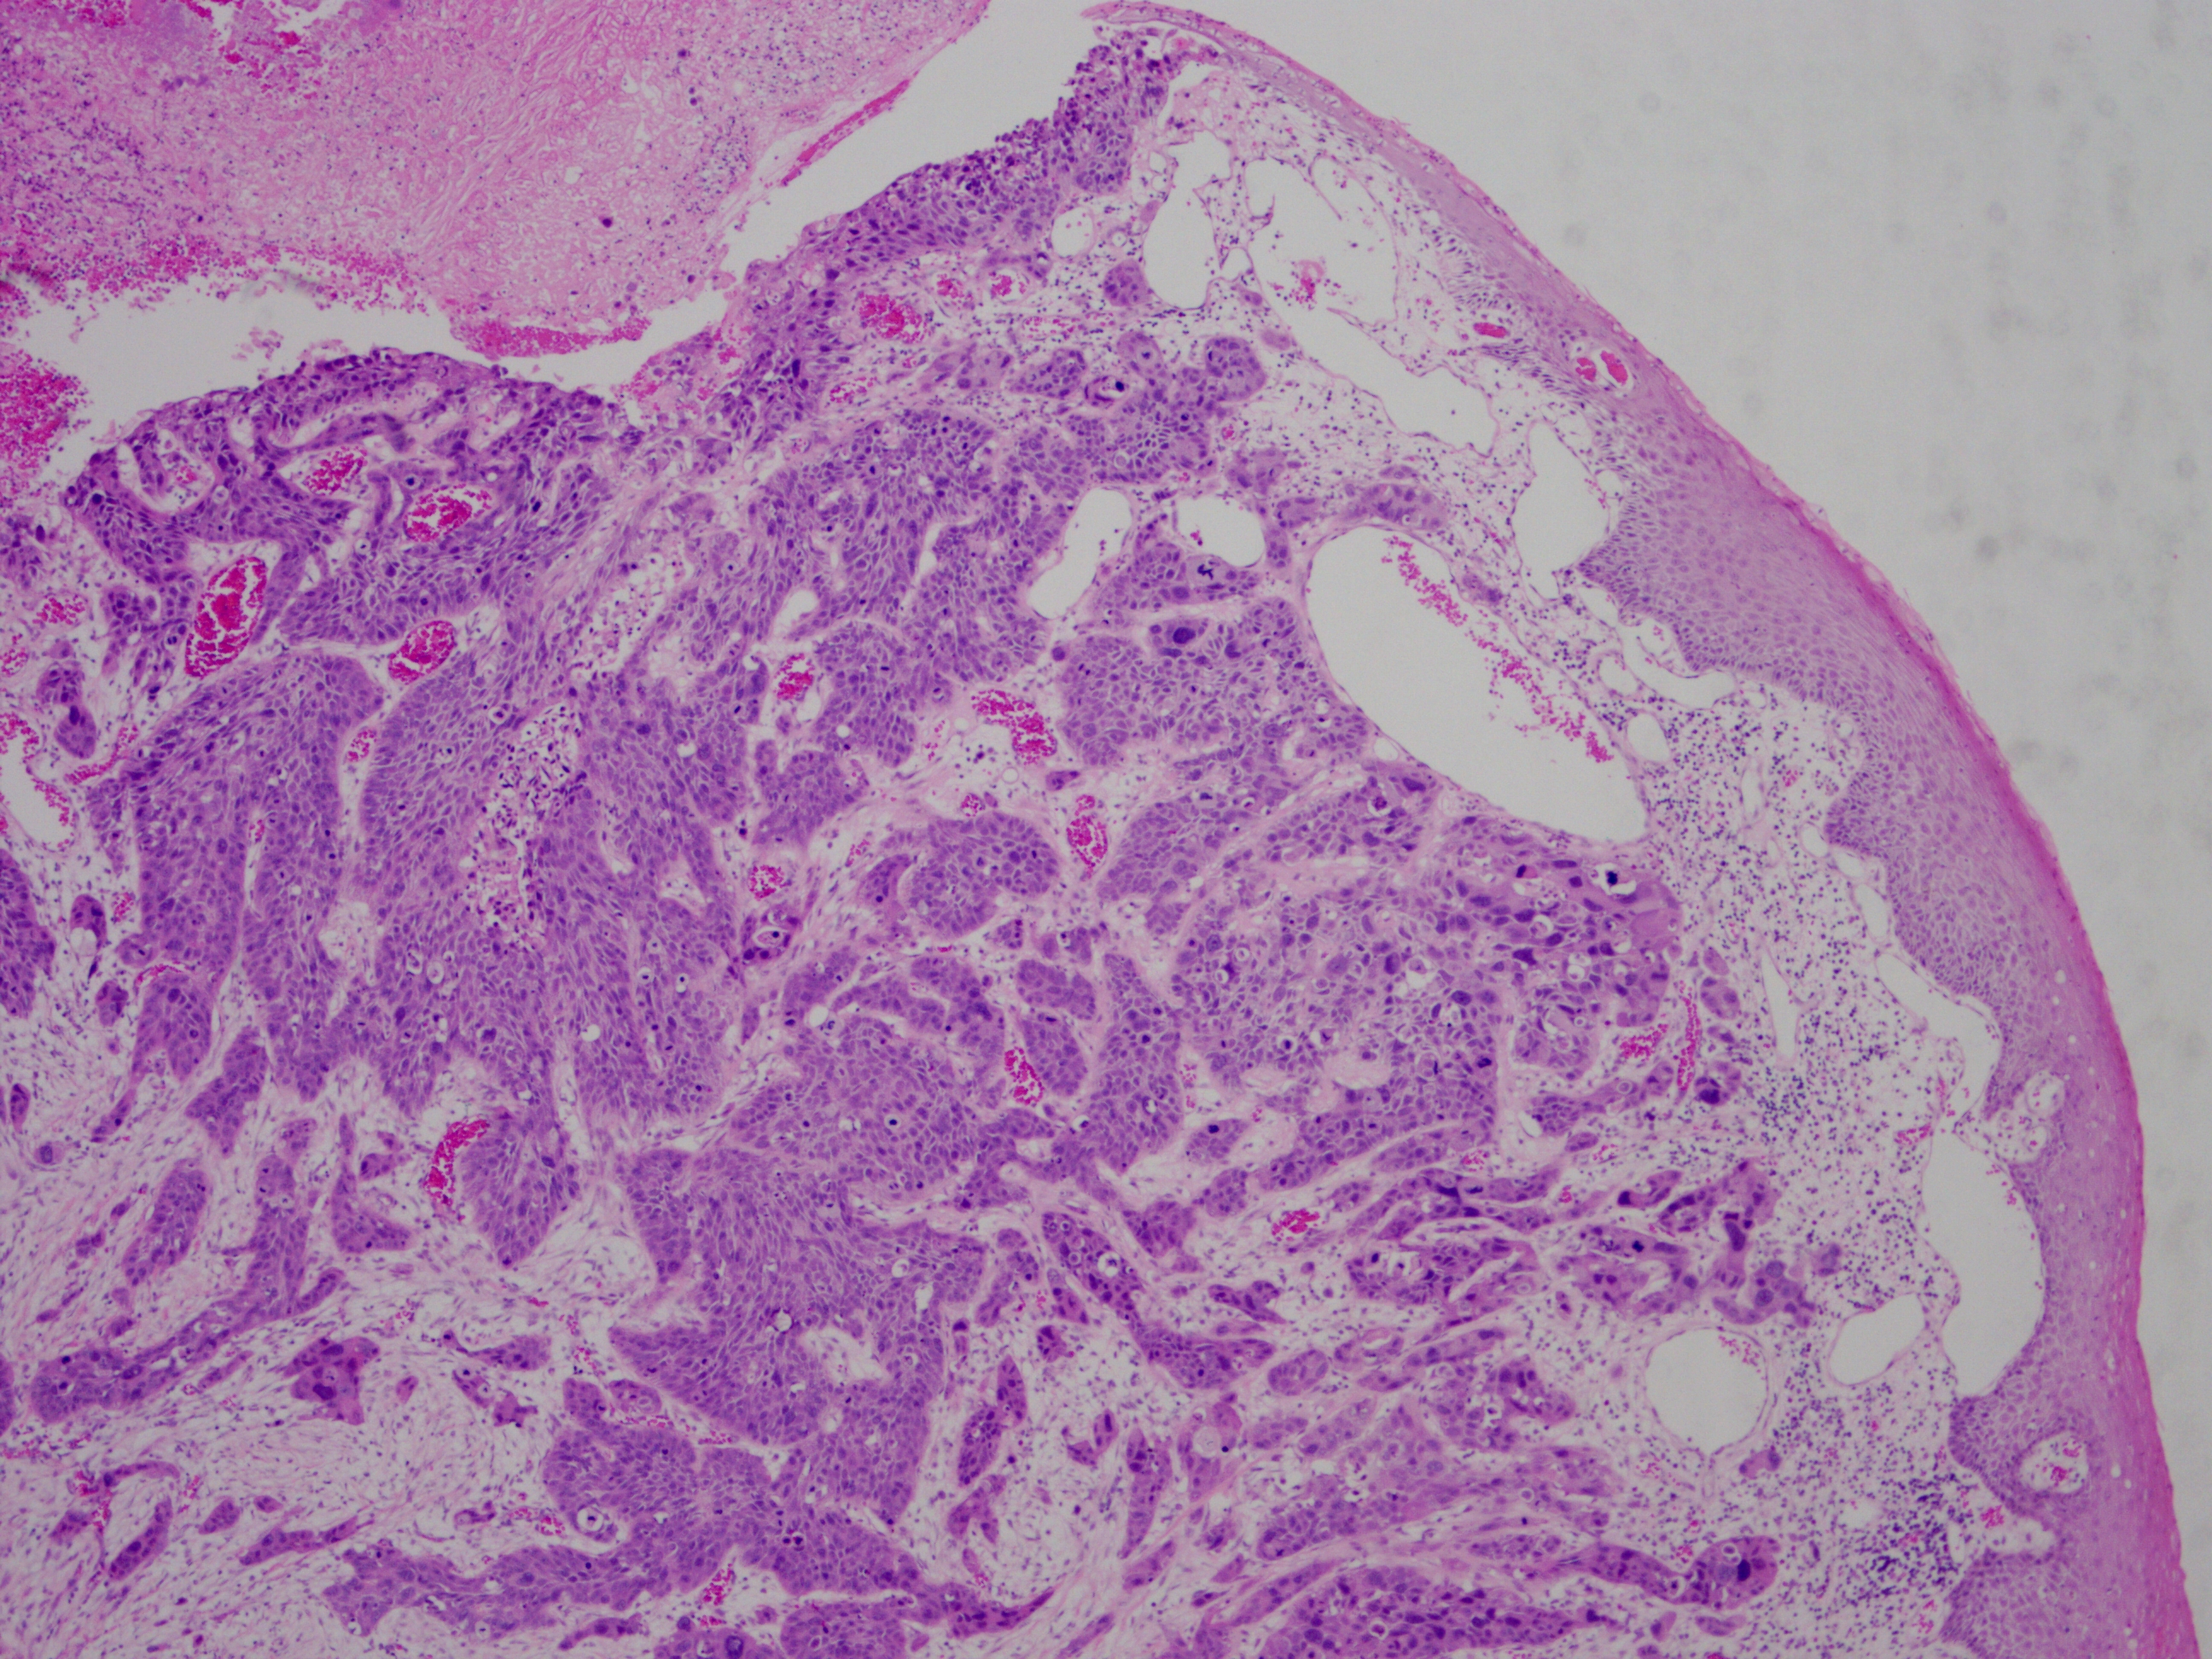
Above: ×40.
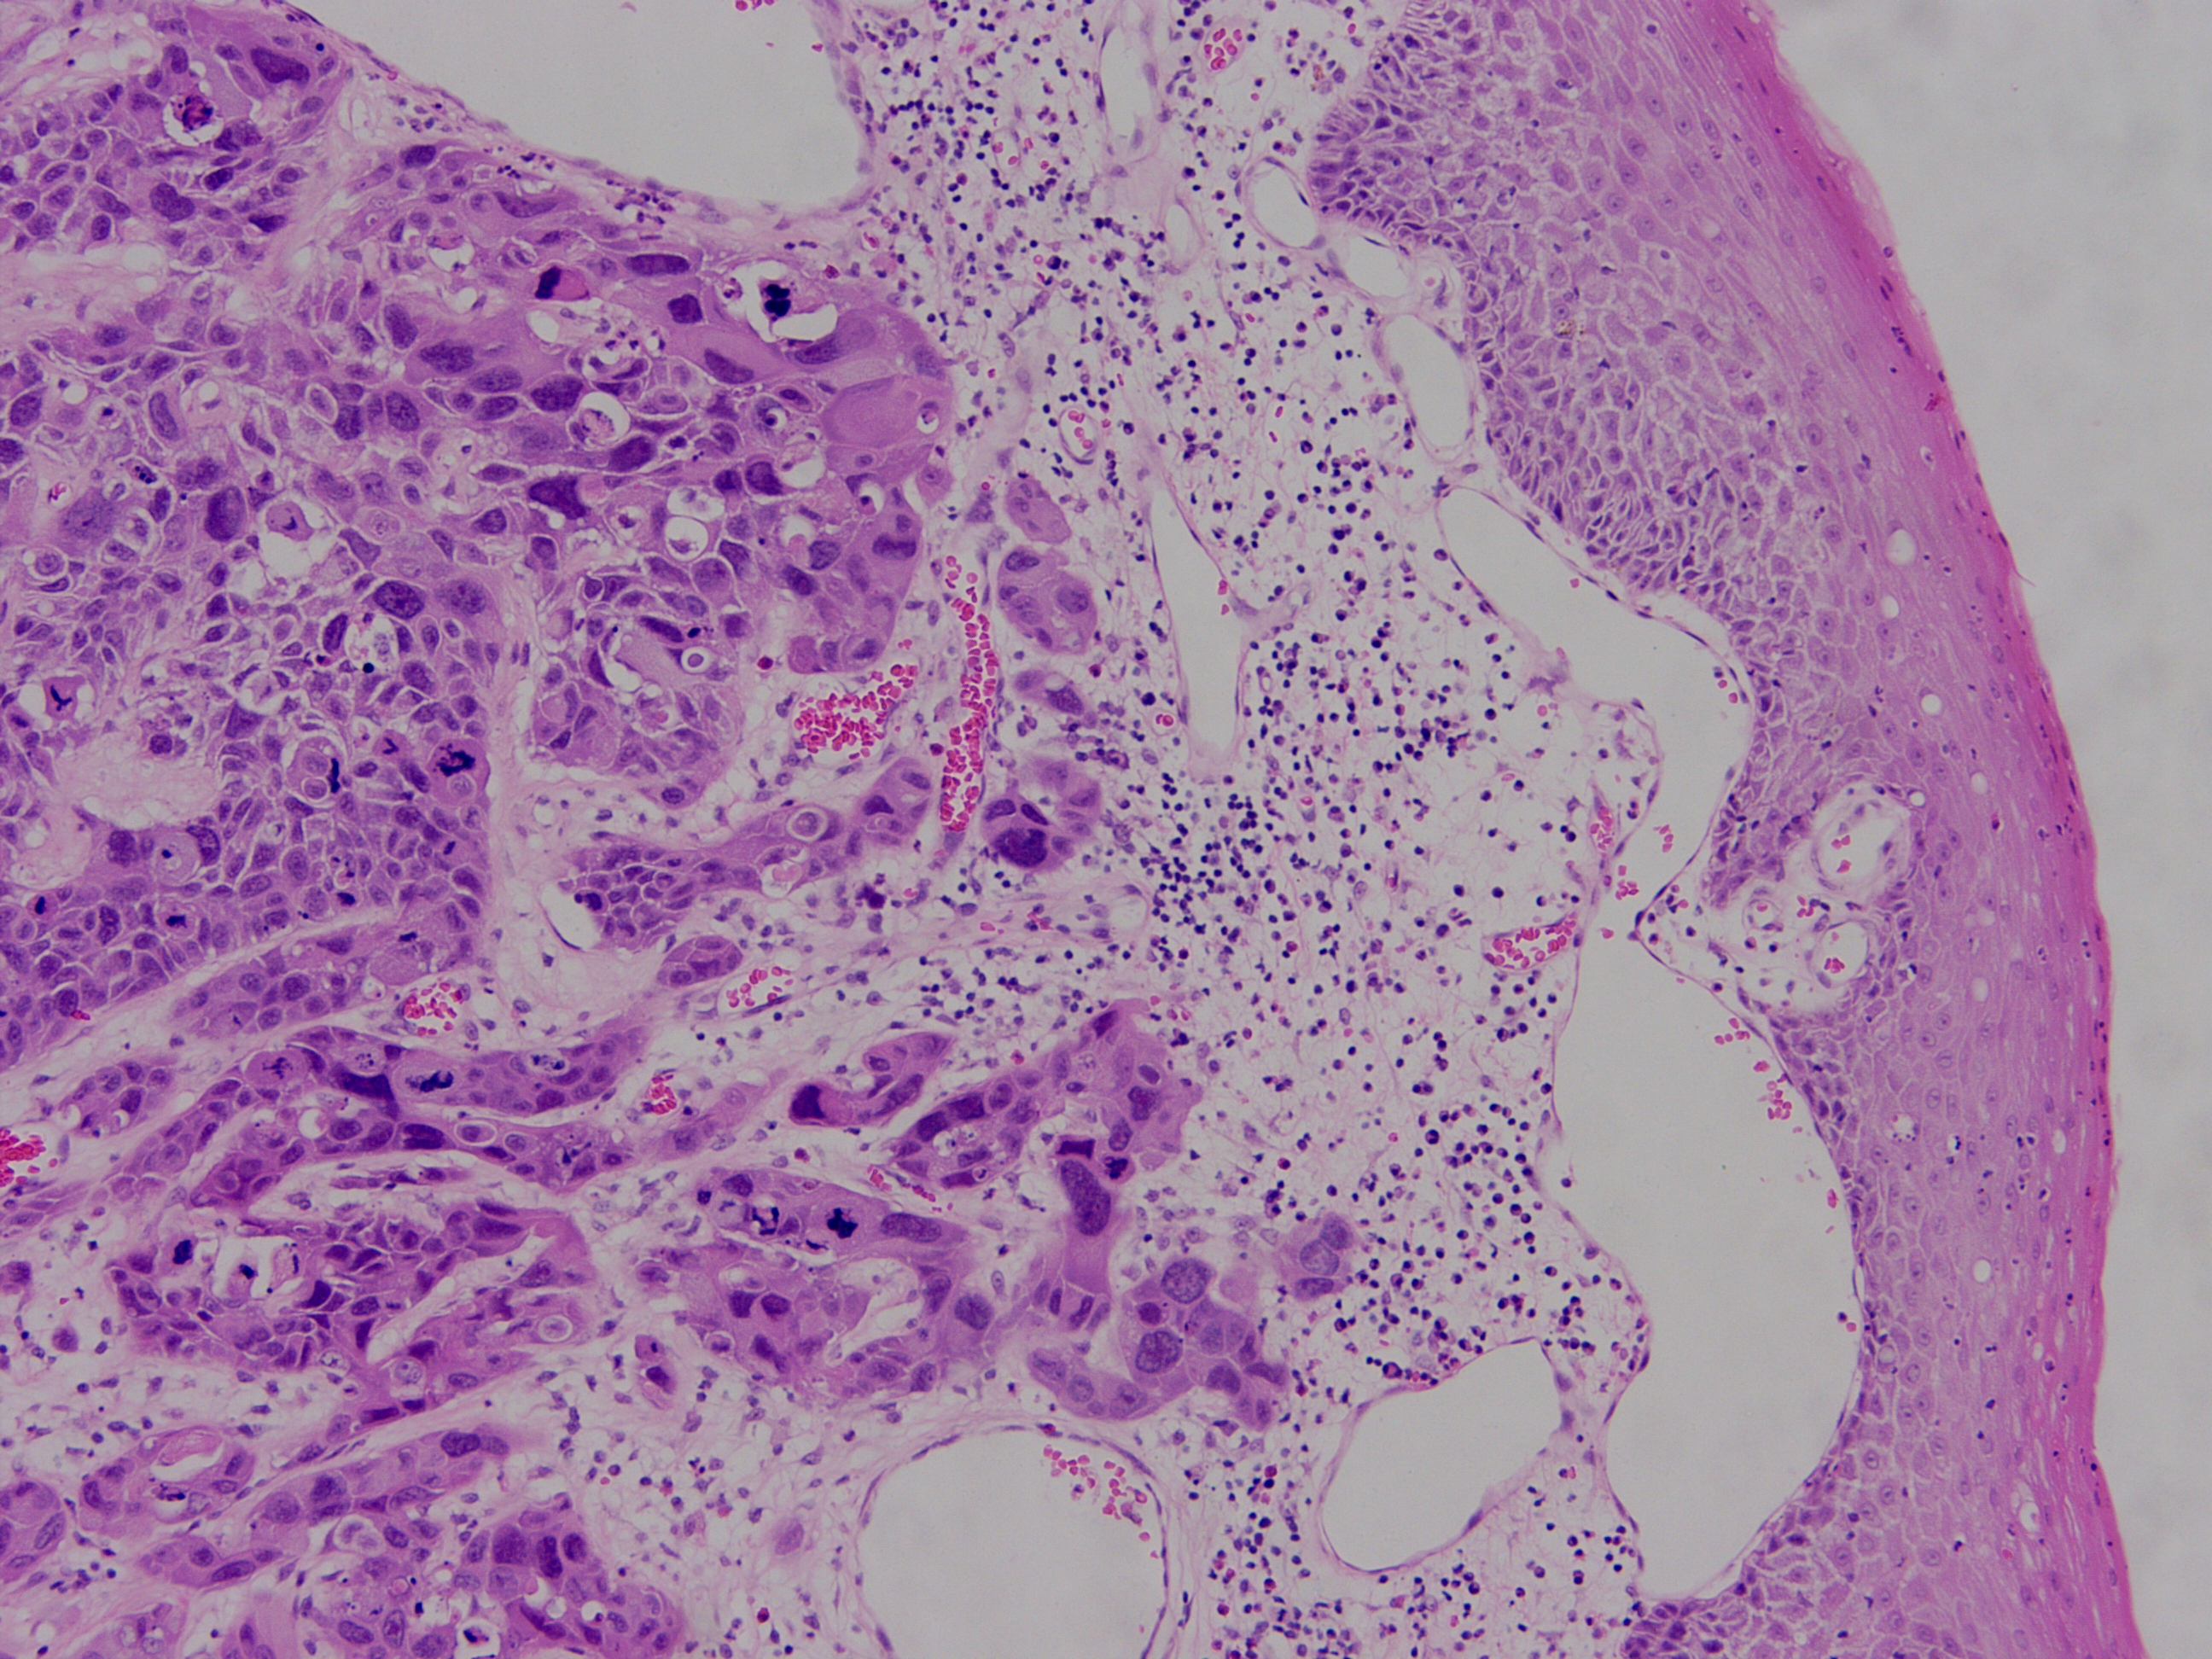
Above: ×100.
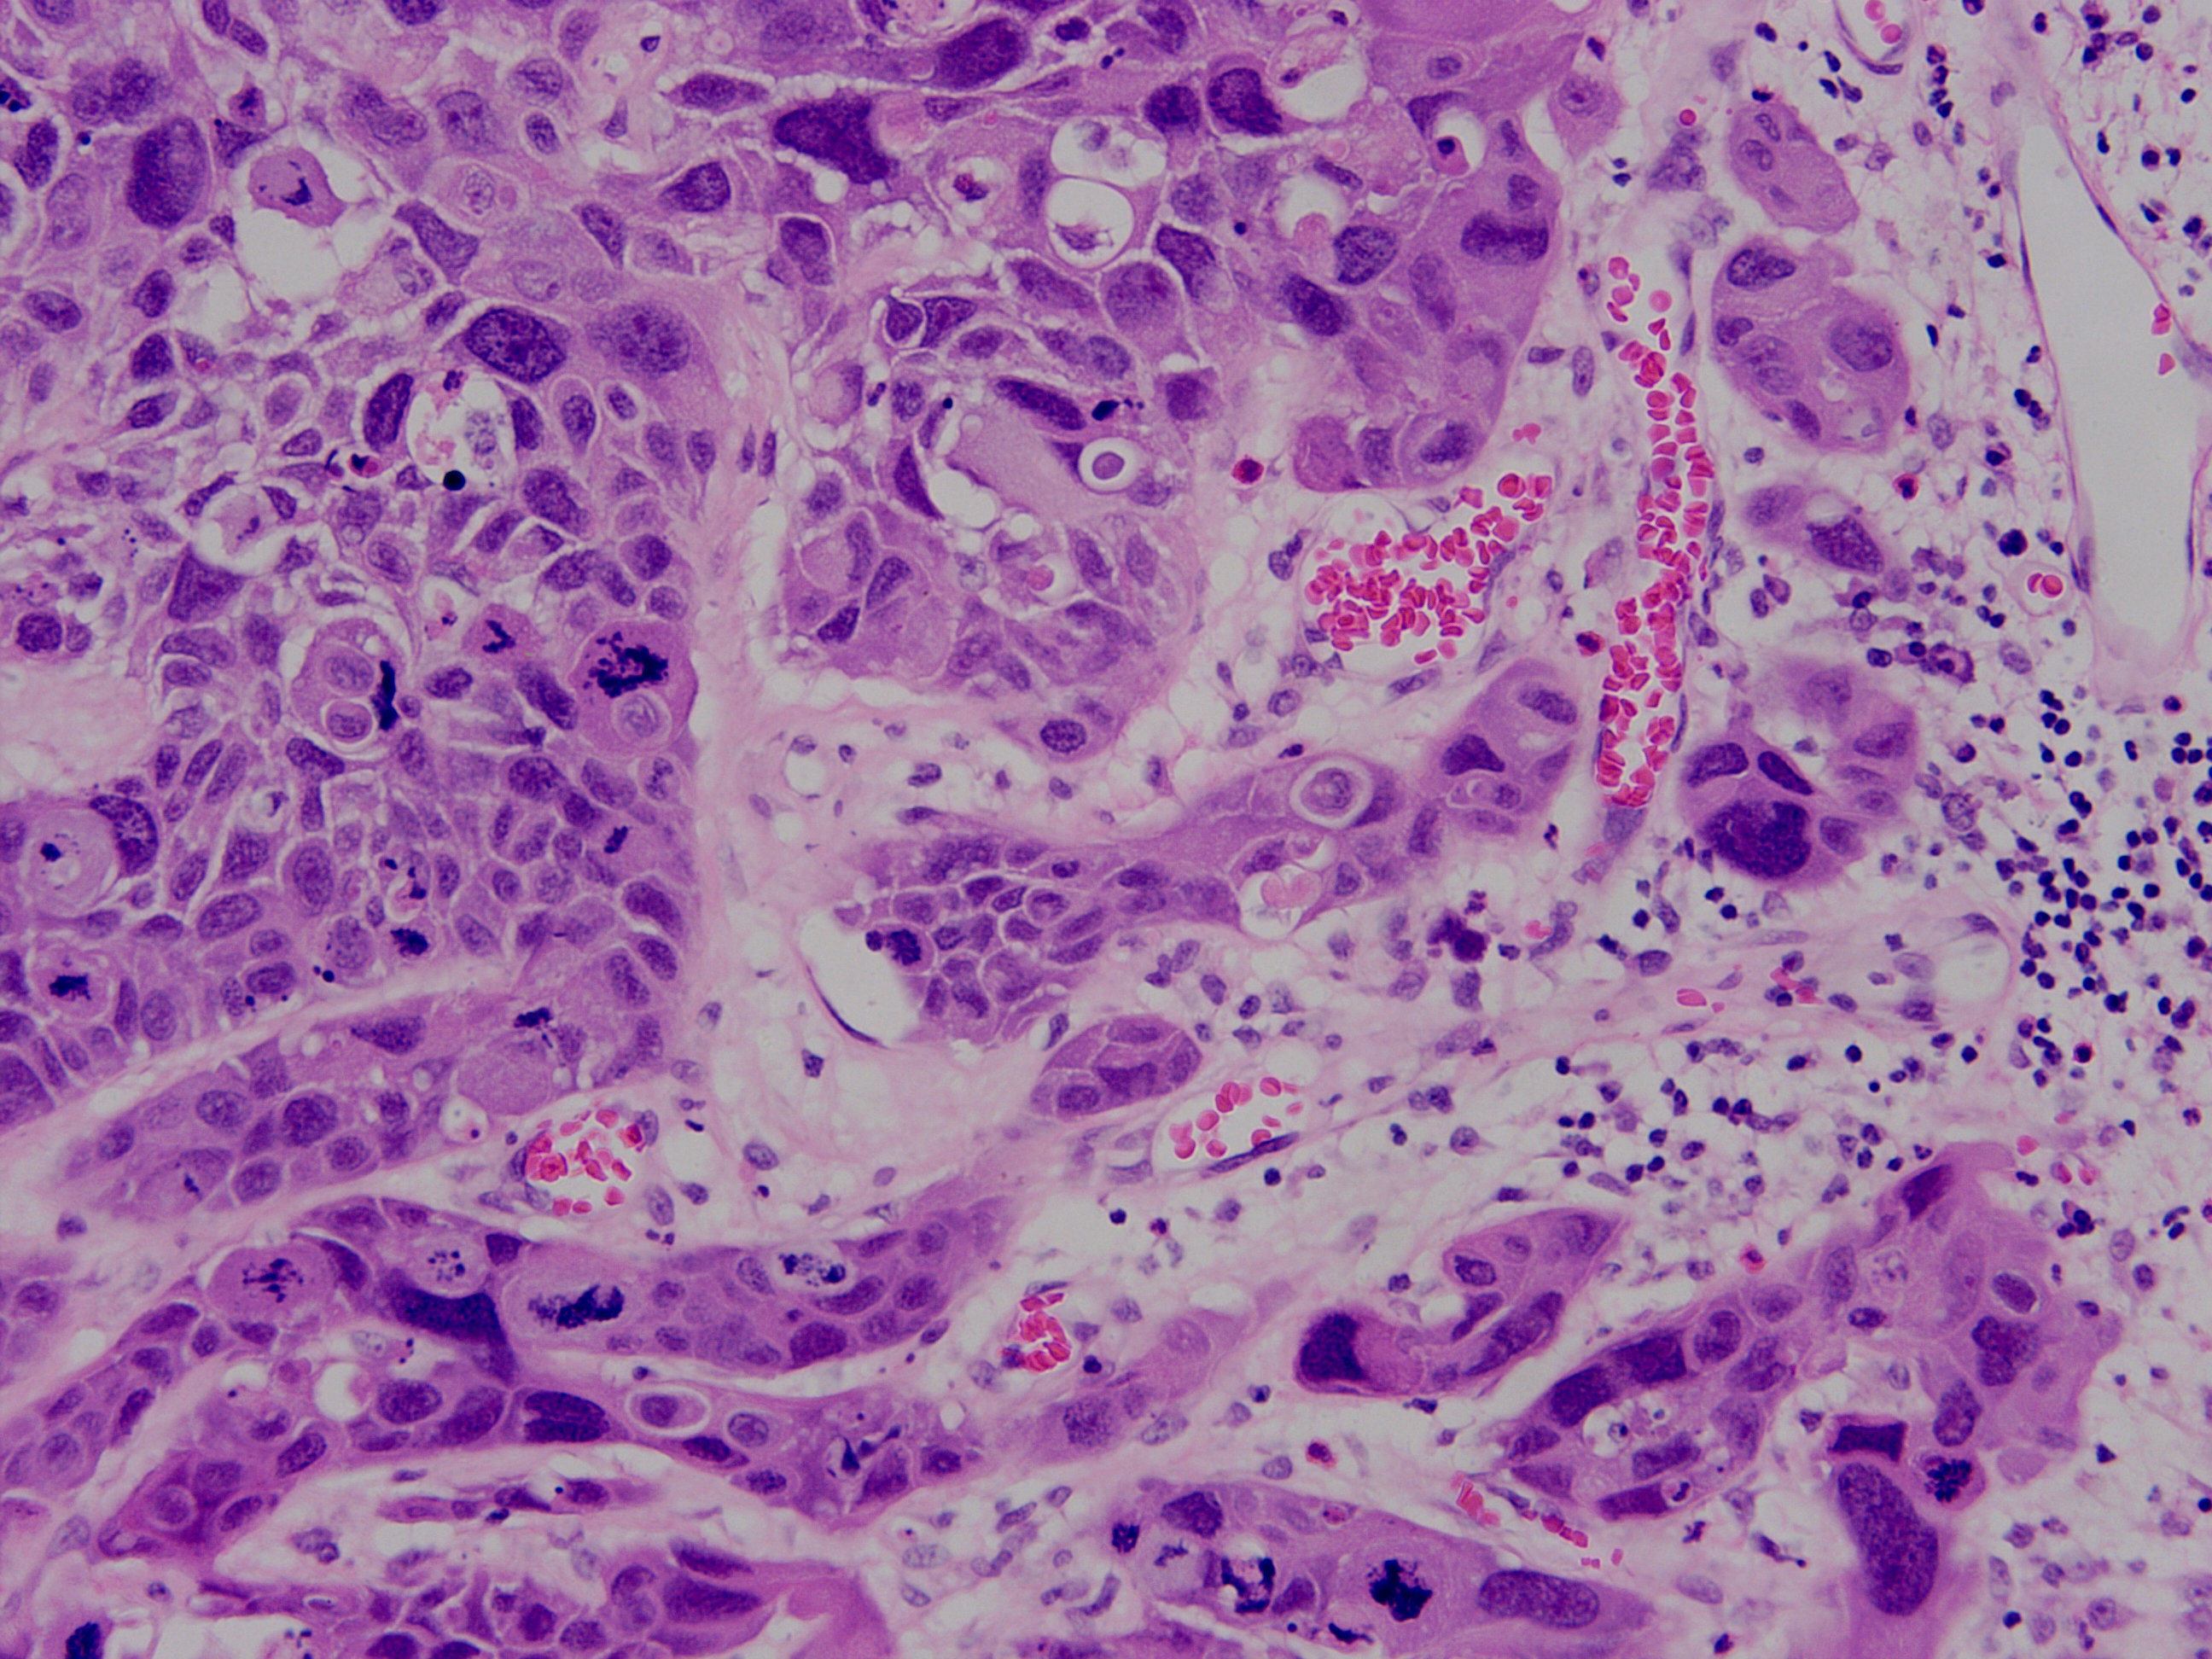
Above: ×200.
Formalin-fixed, paraffin-embedded tissue from the gingiva or jaw, stained with H&E; three views of one area from the lesion.
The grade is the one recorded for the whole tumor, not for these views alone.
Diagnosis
Poorly differentiated squamous cell carcinoma of the gingiva or jaw.